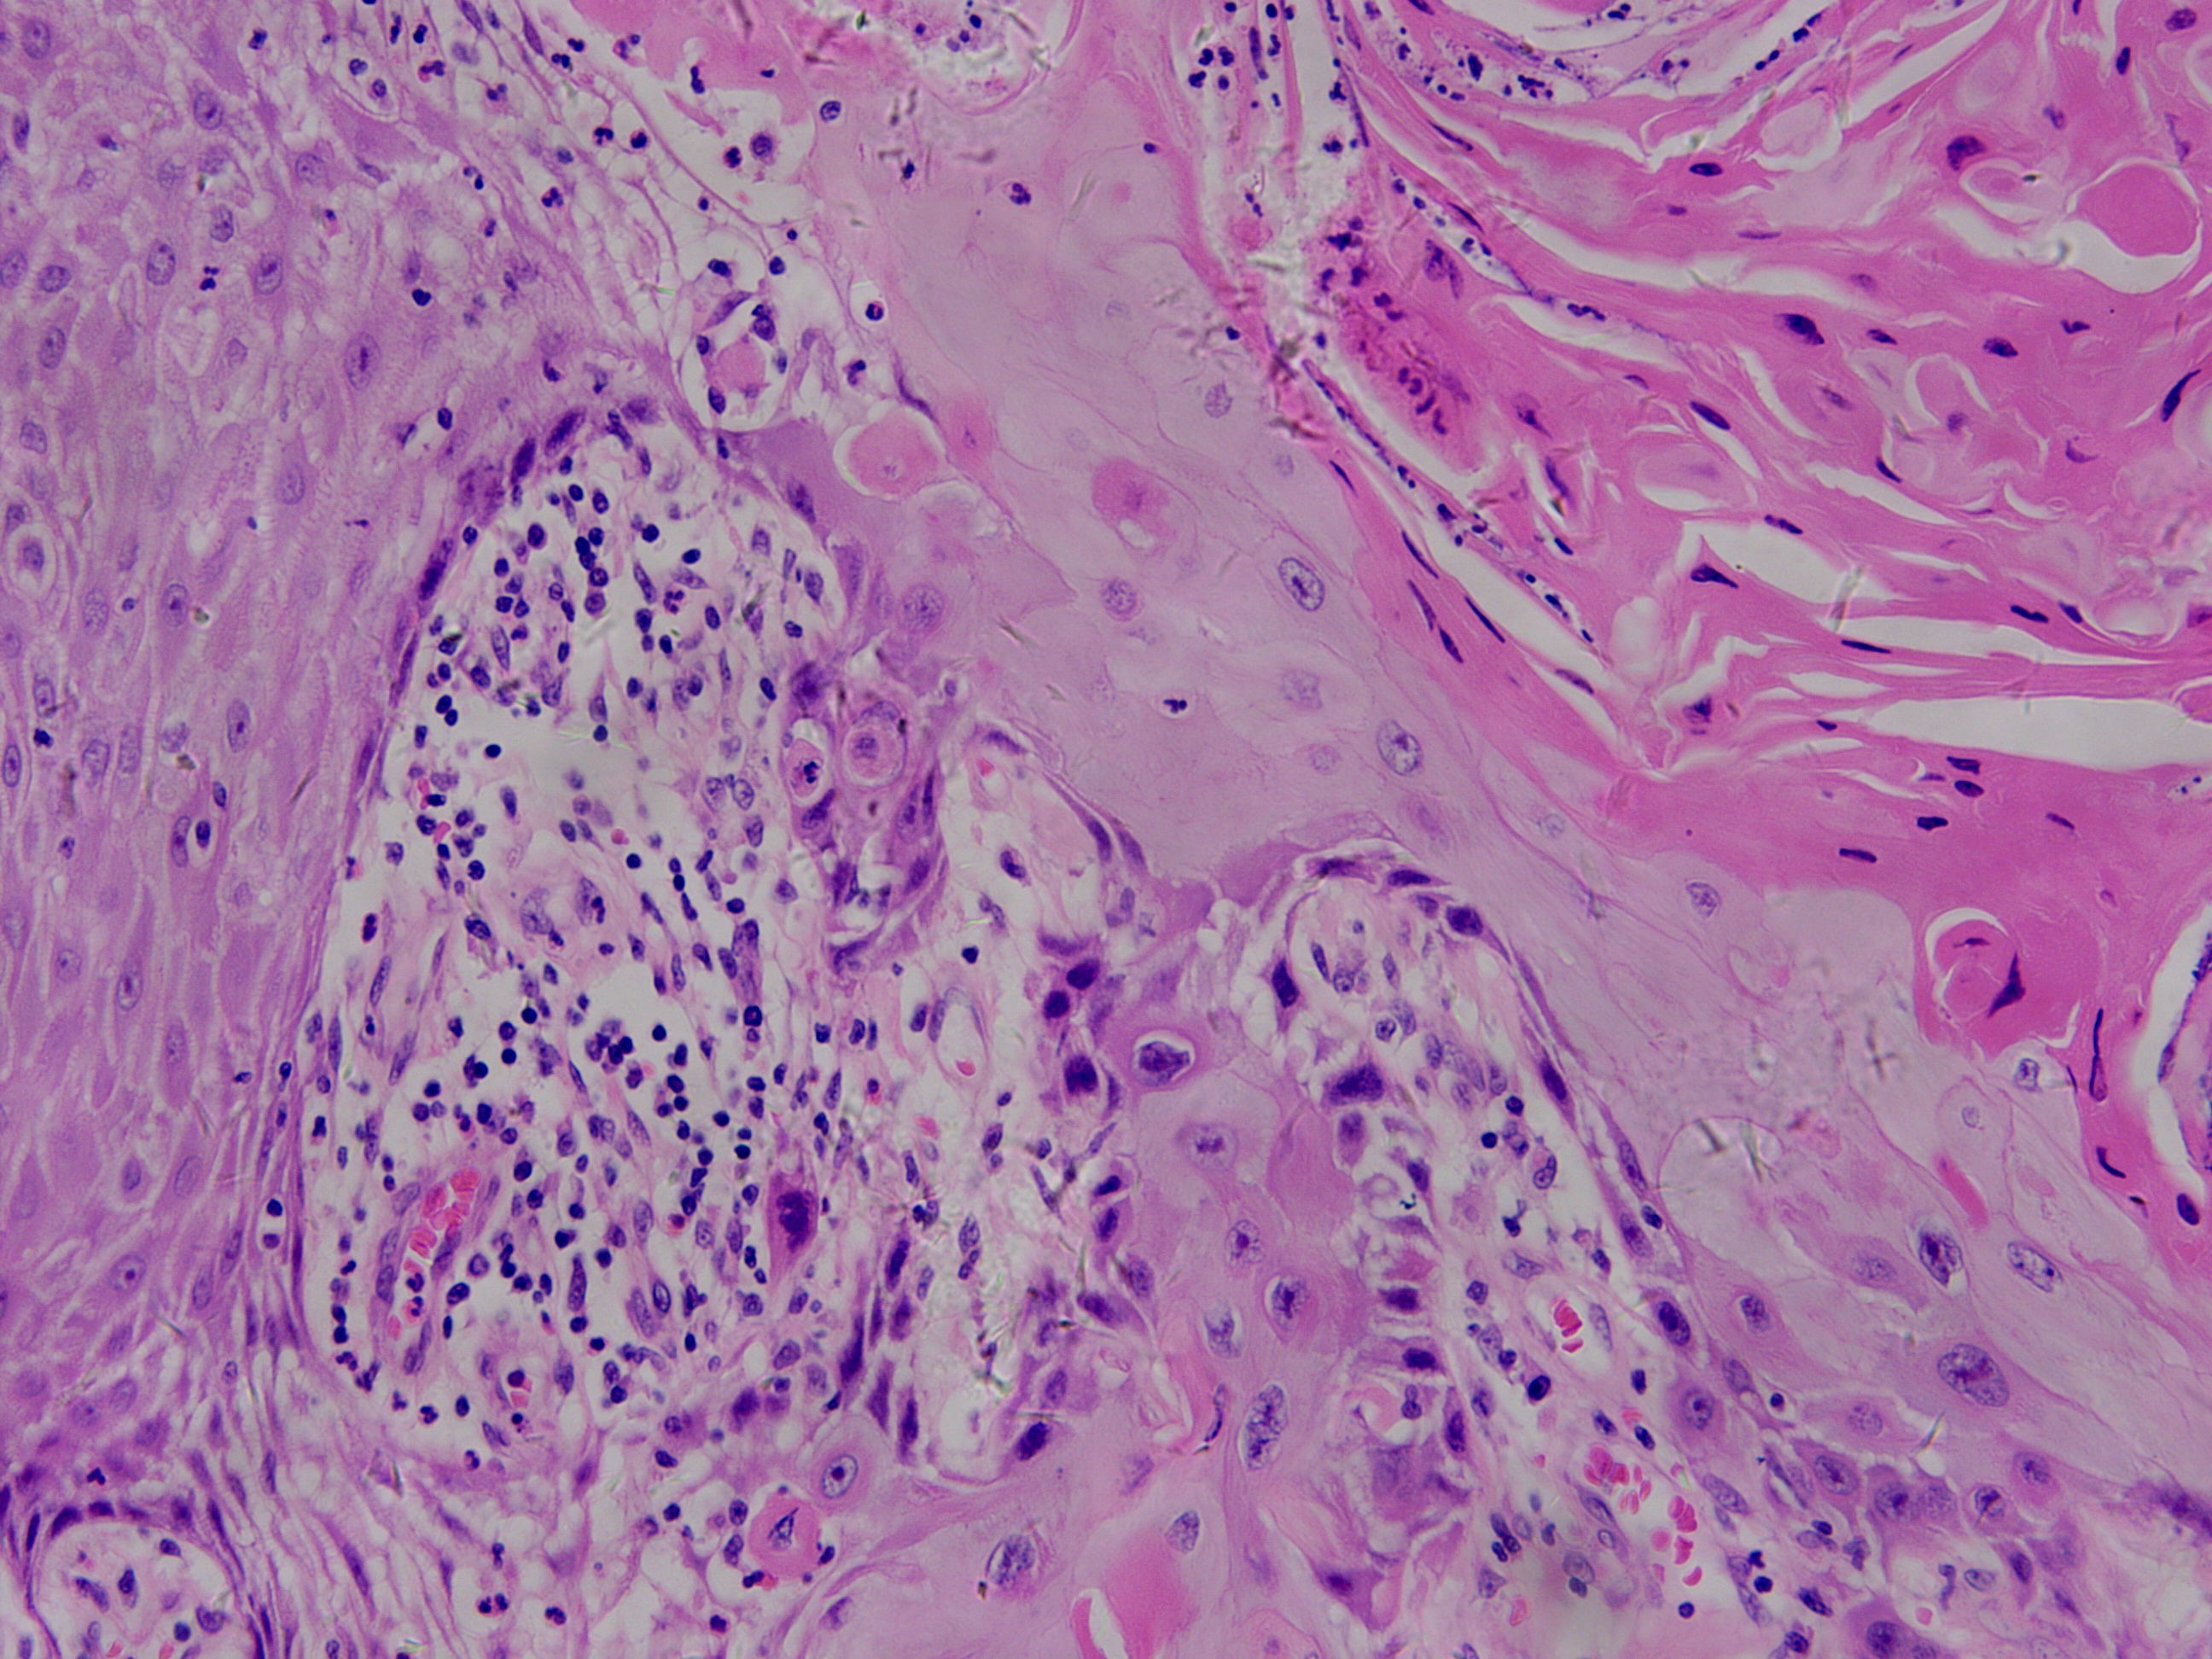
Above: 20× objective.
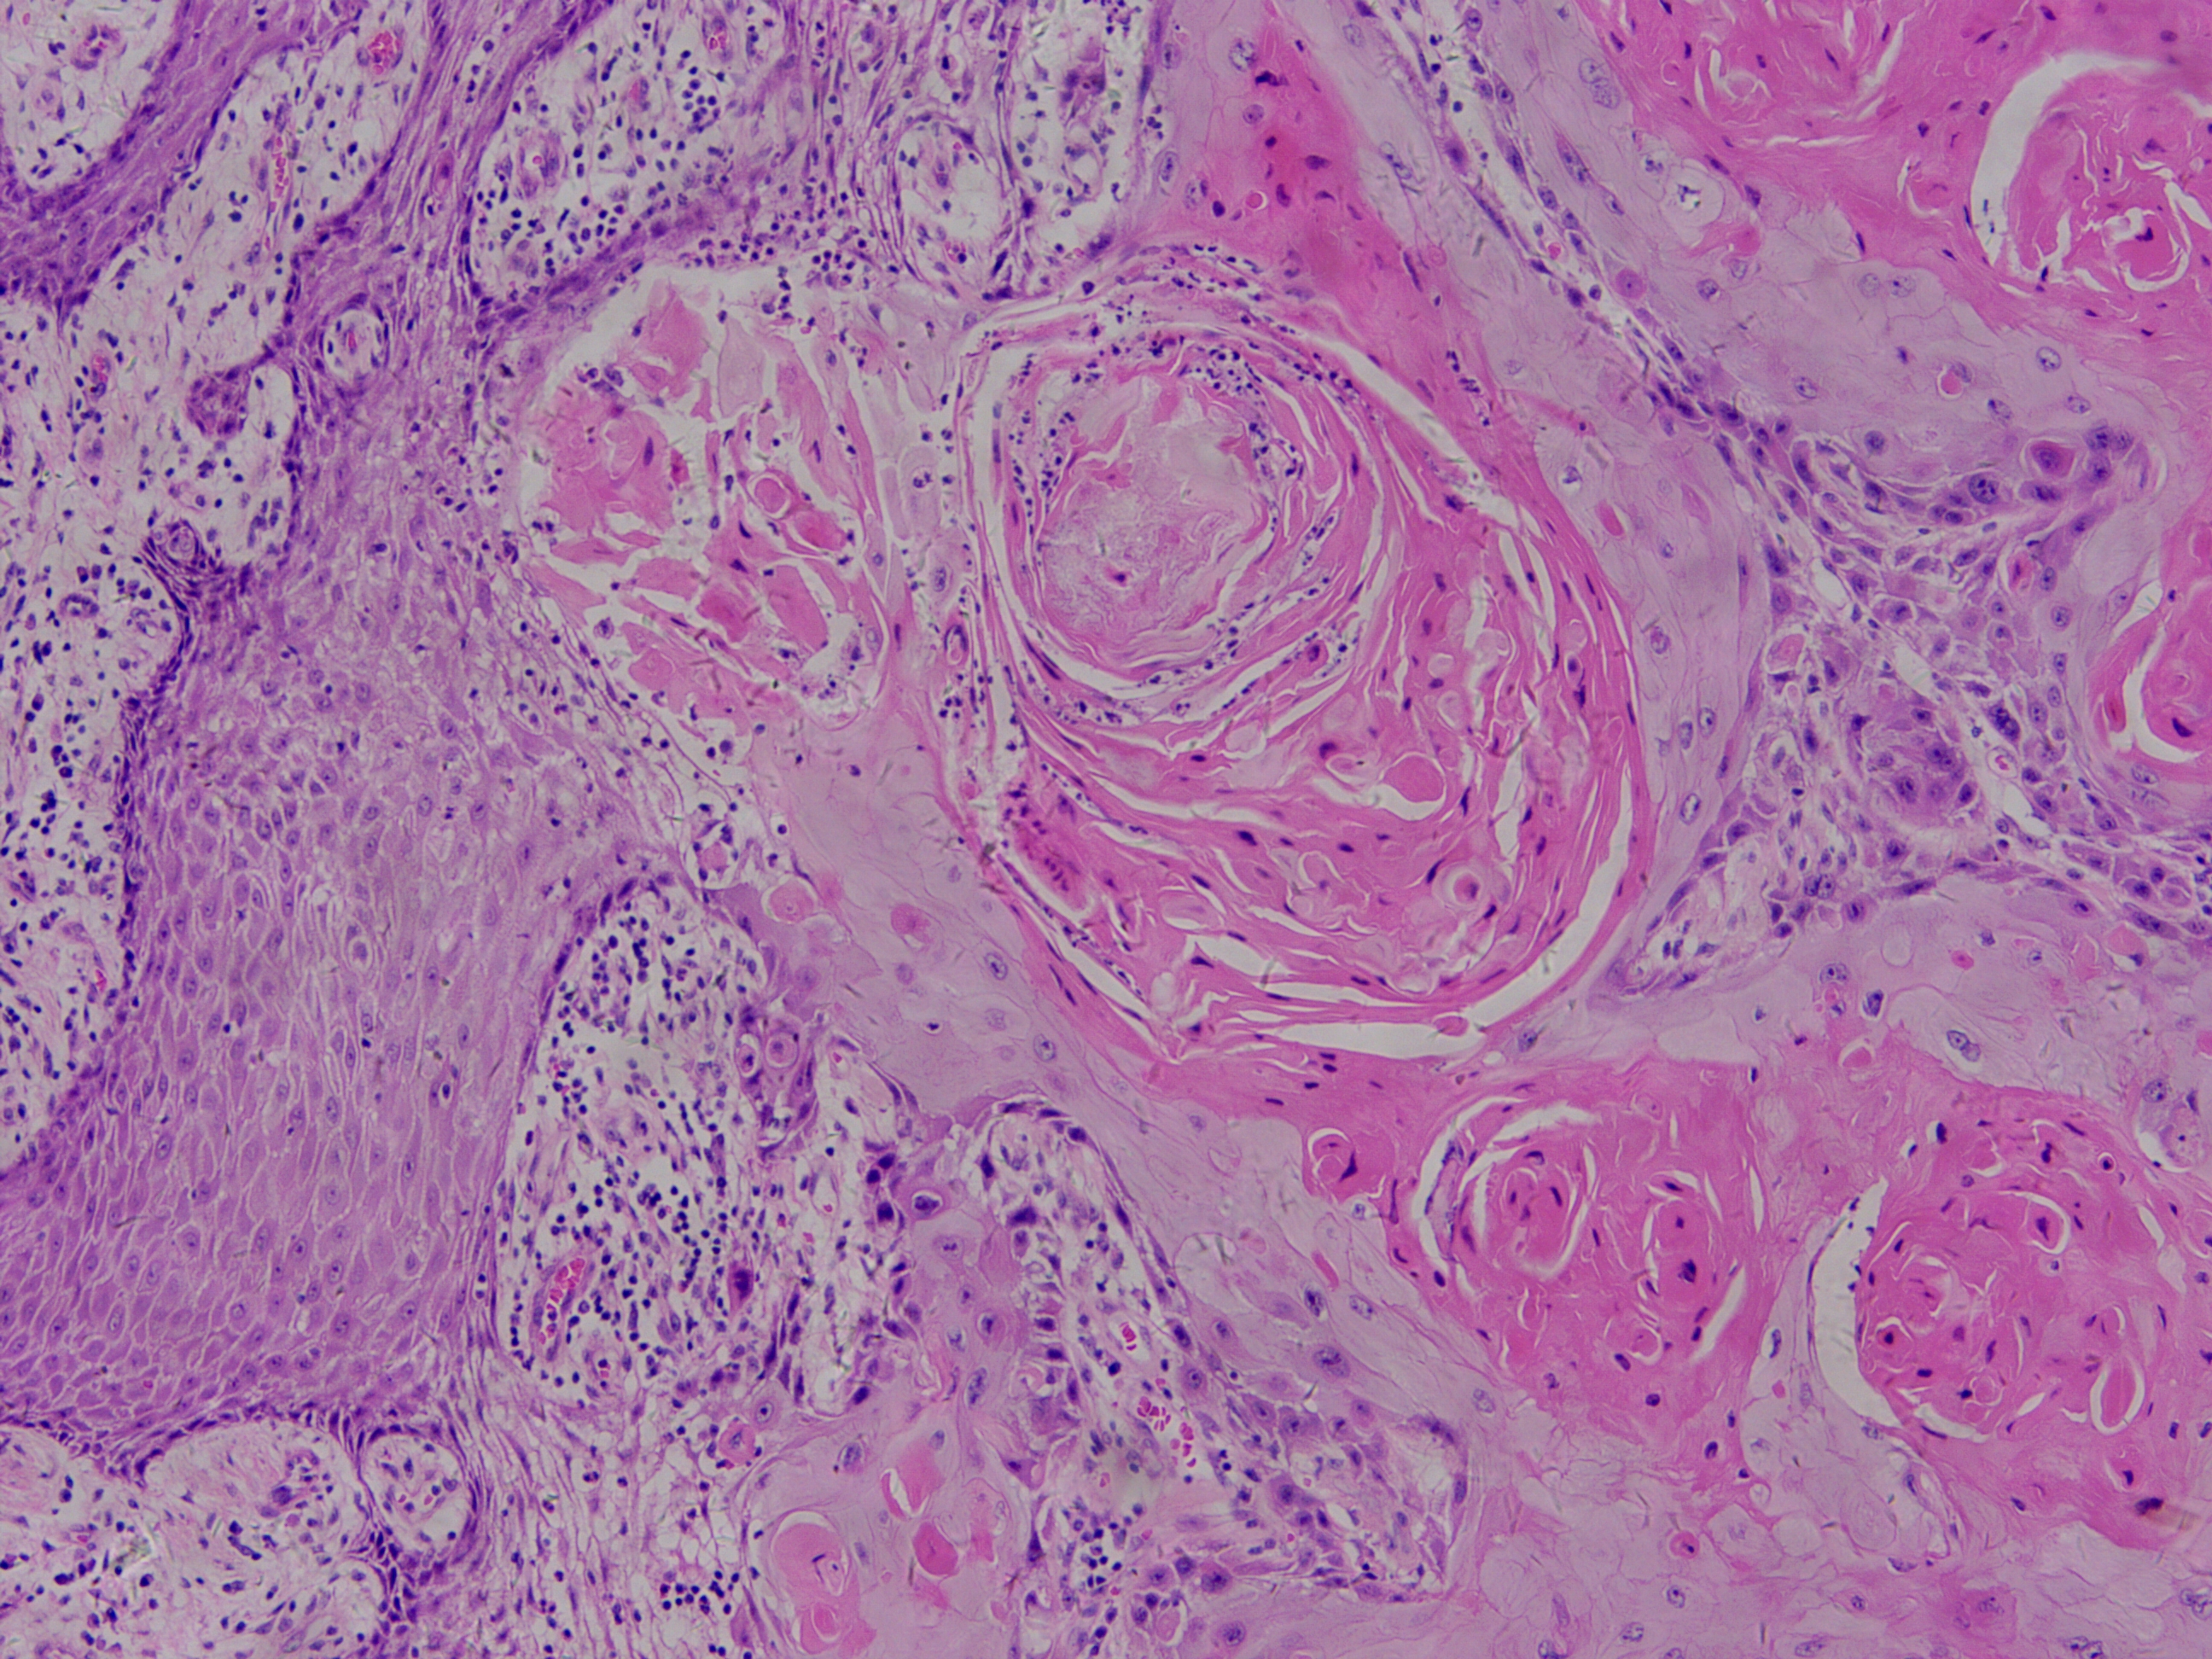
Above: 10× objective.
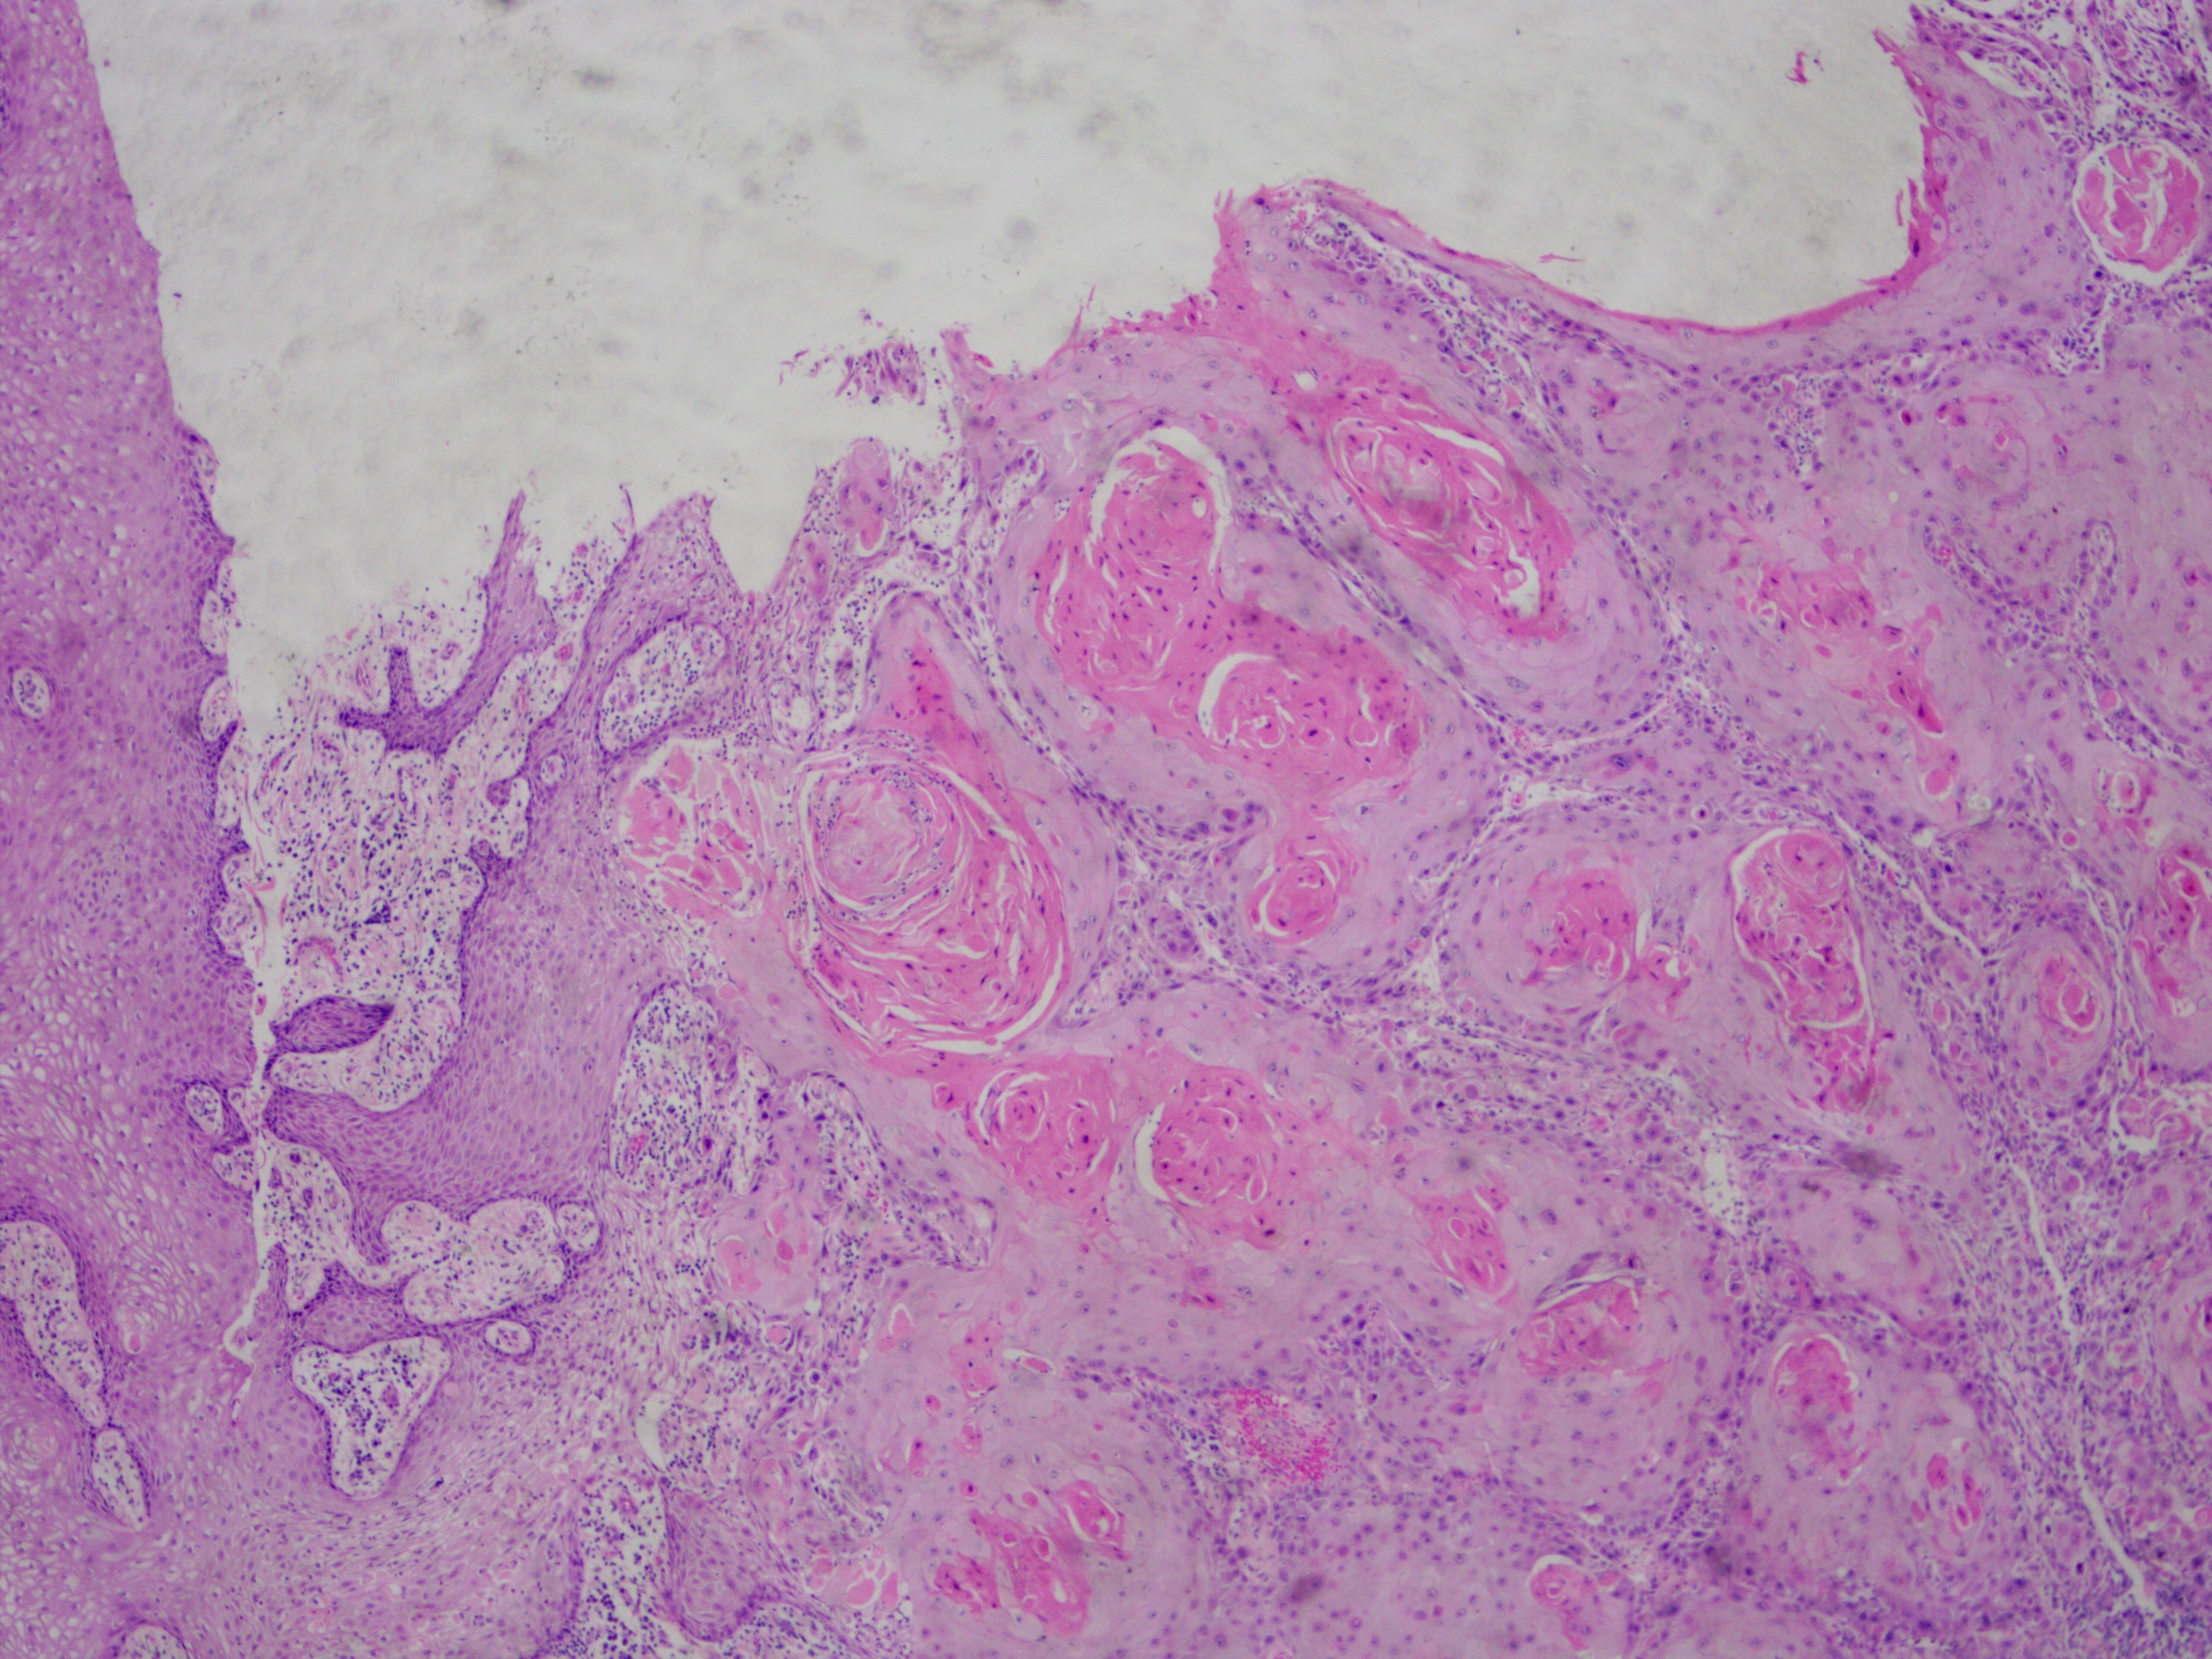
Above: 4× objective.
Histology of a lesion of the gingiva or jaw (H&E). The pathologist photographed the tumor.
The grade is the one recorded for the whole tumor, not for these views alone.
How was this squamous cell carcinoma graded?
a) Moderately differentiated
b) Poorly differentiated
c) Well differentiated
Answer: c) Well differentiated.